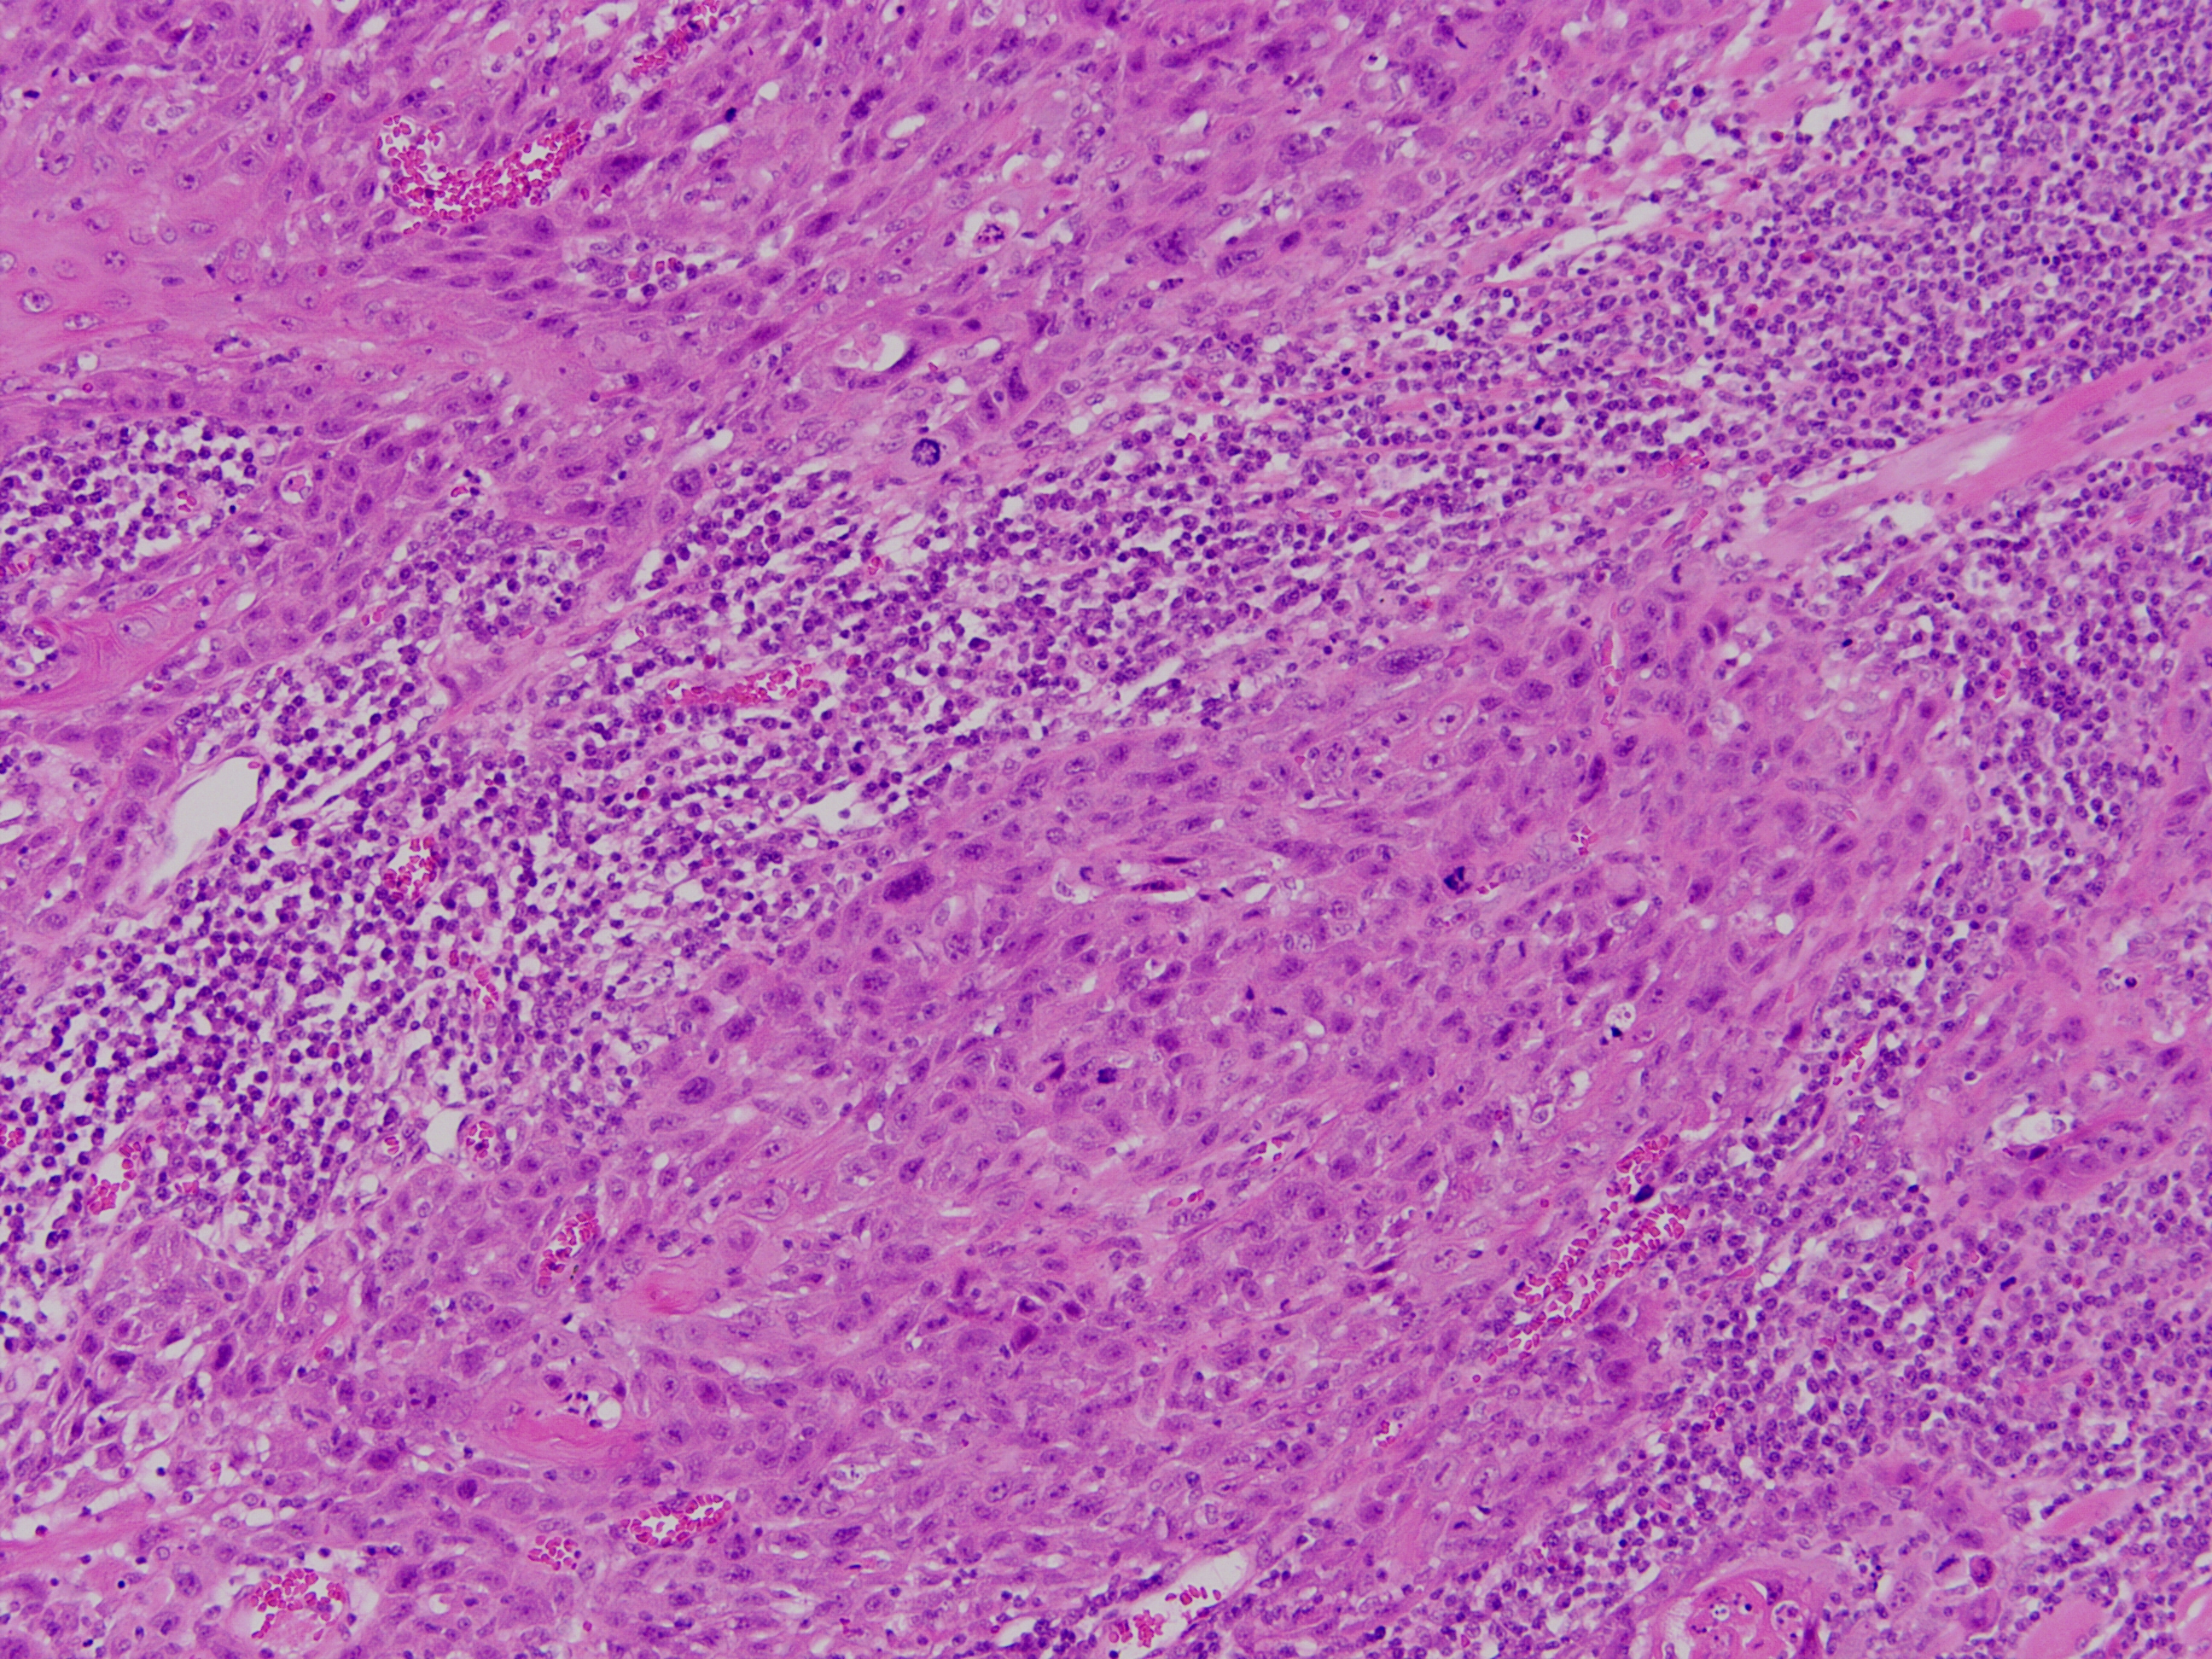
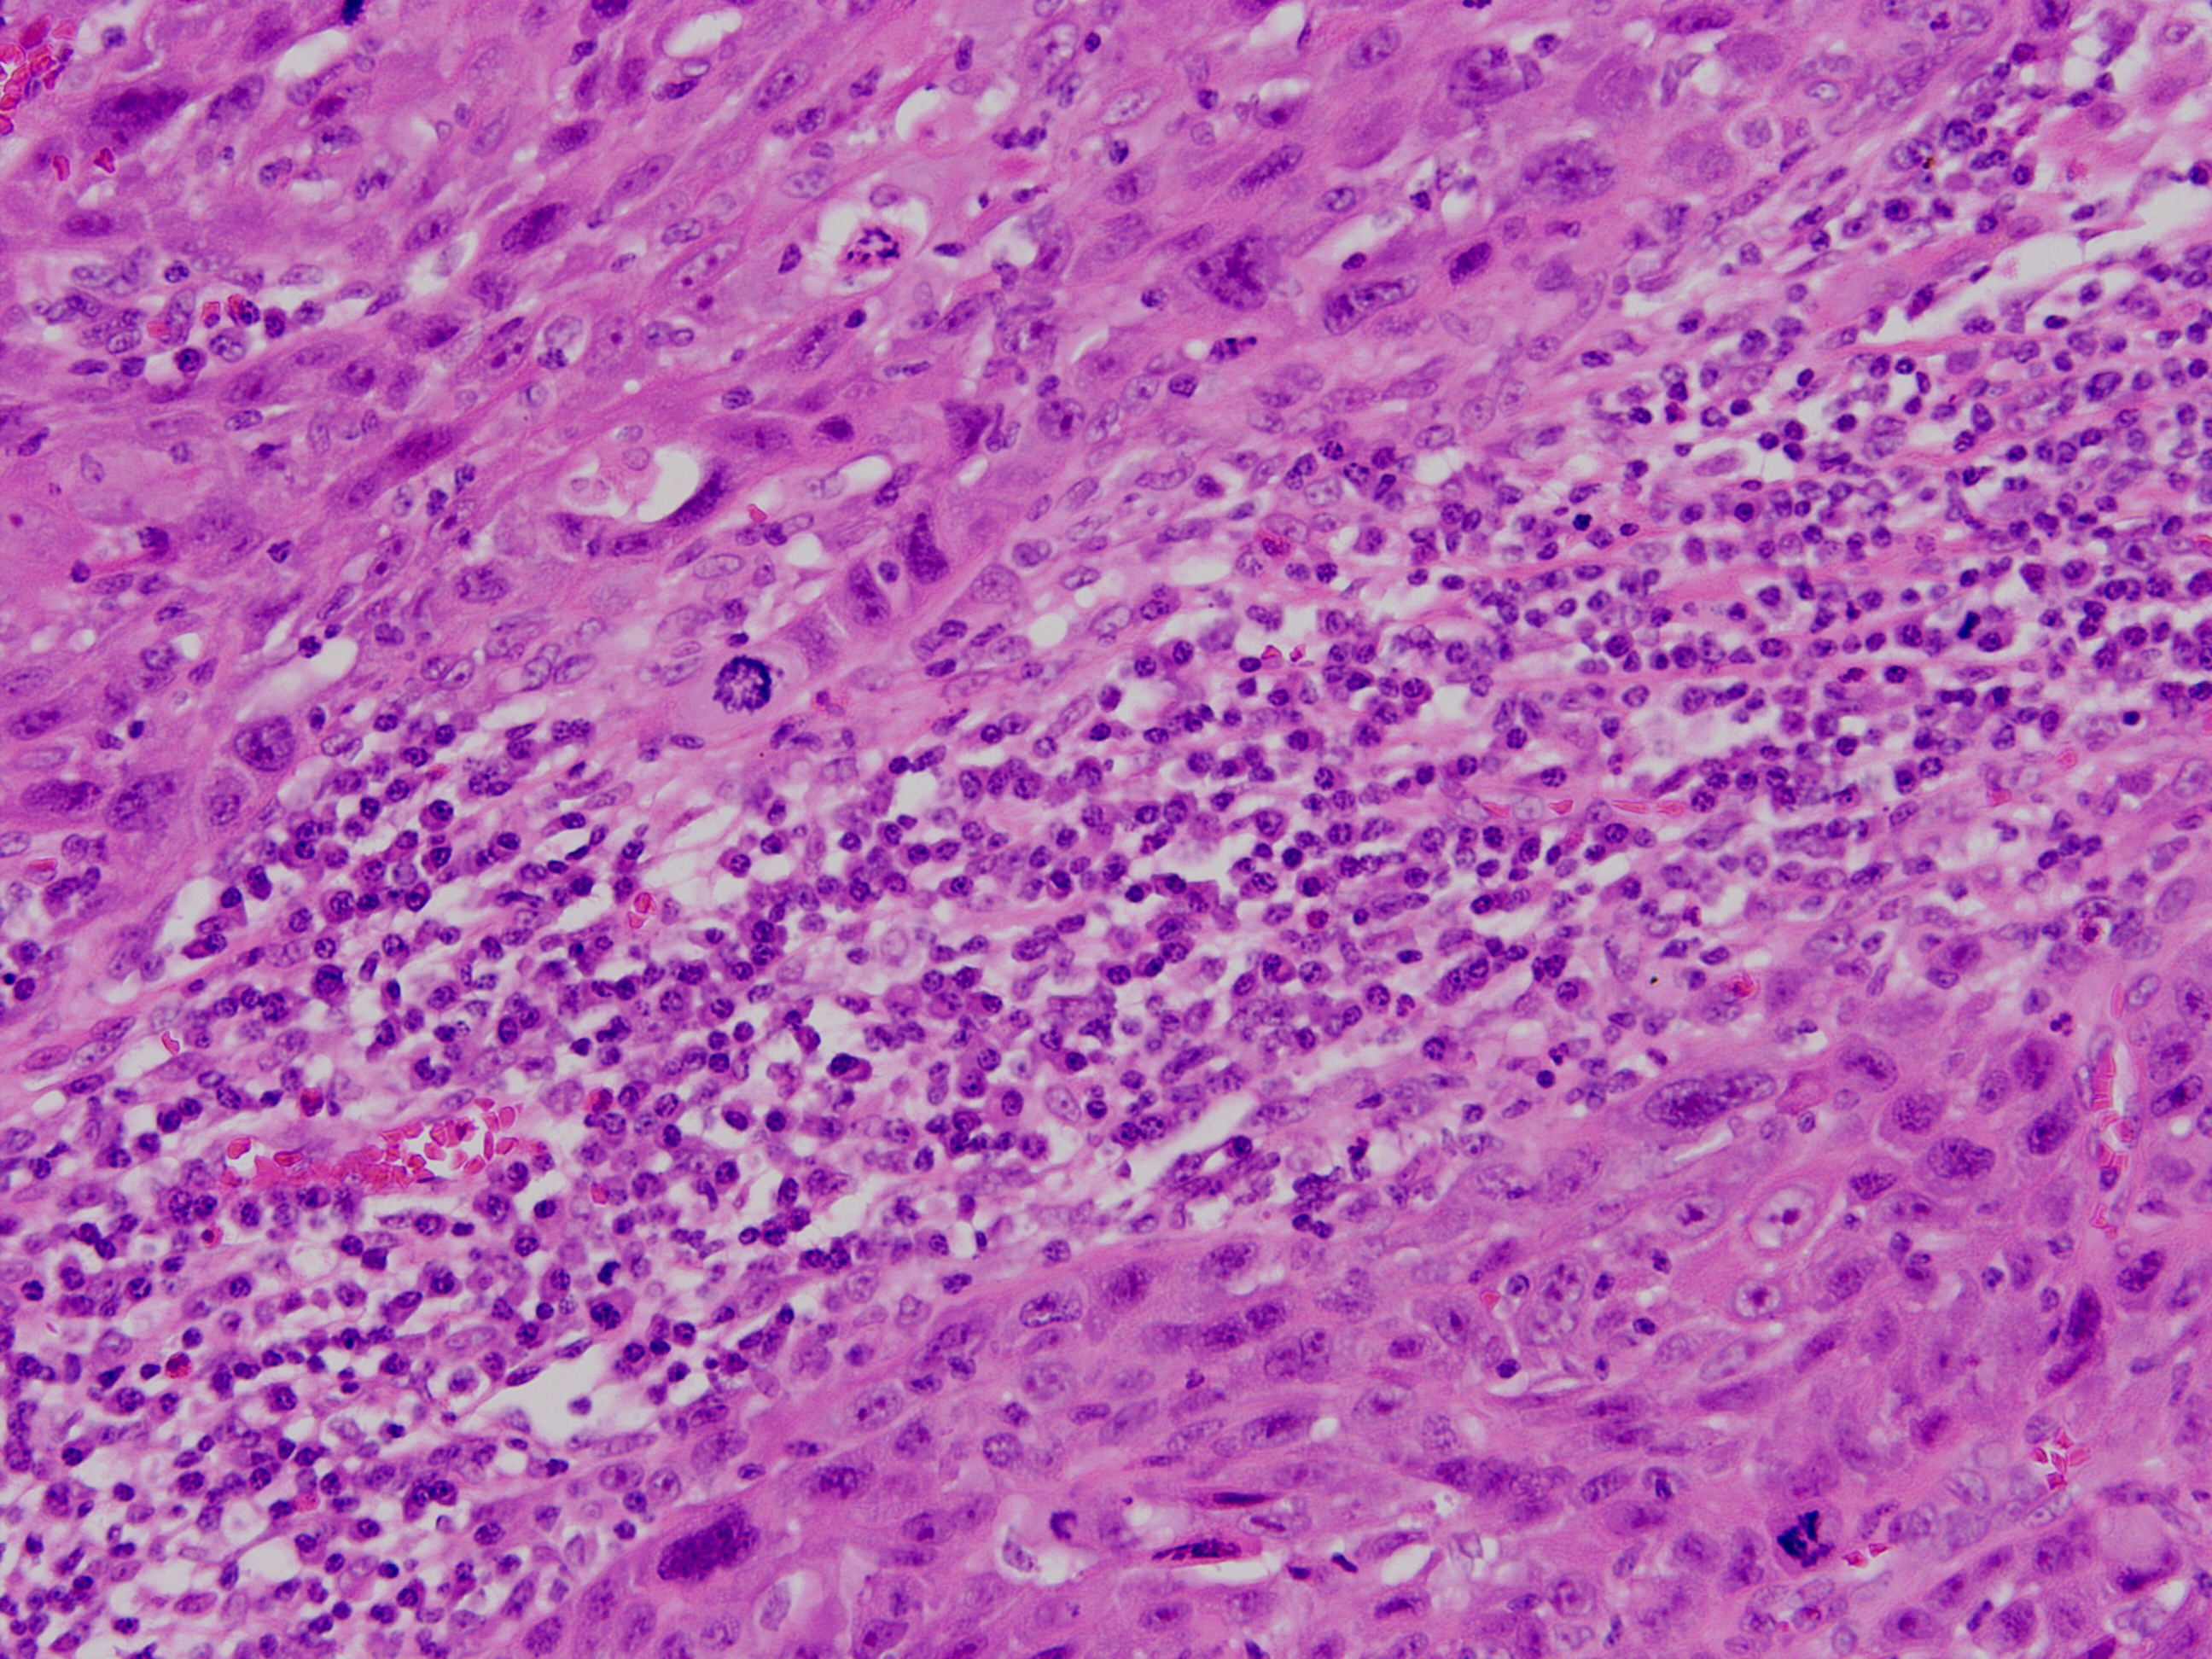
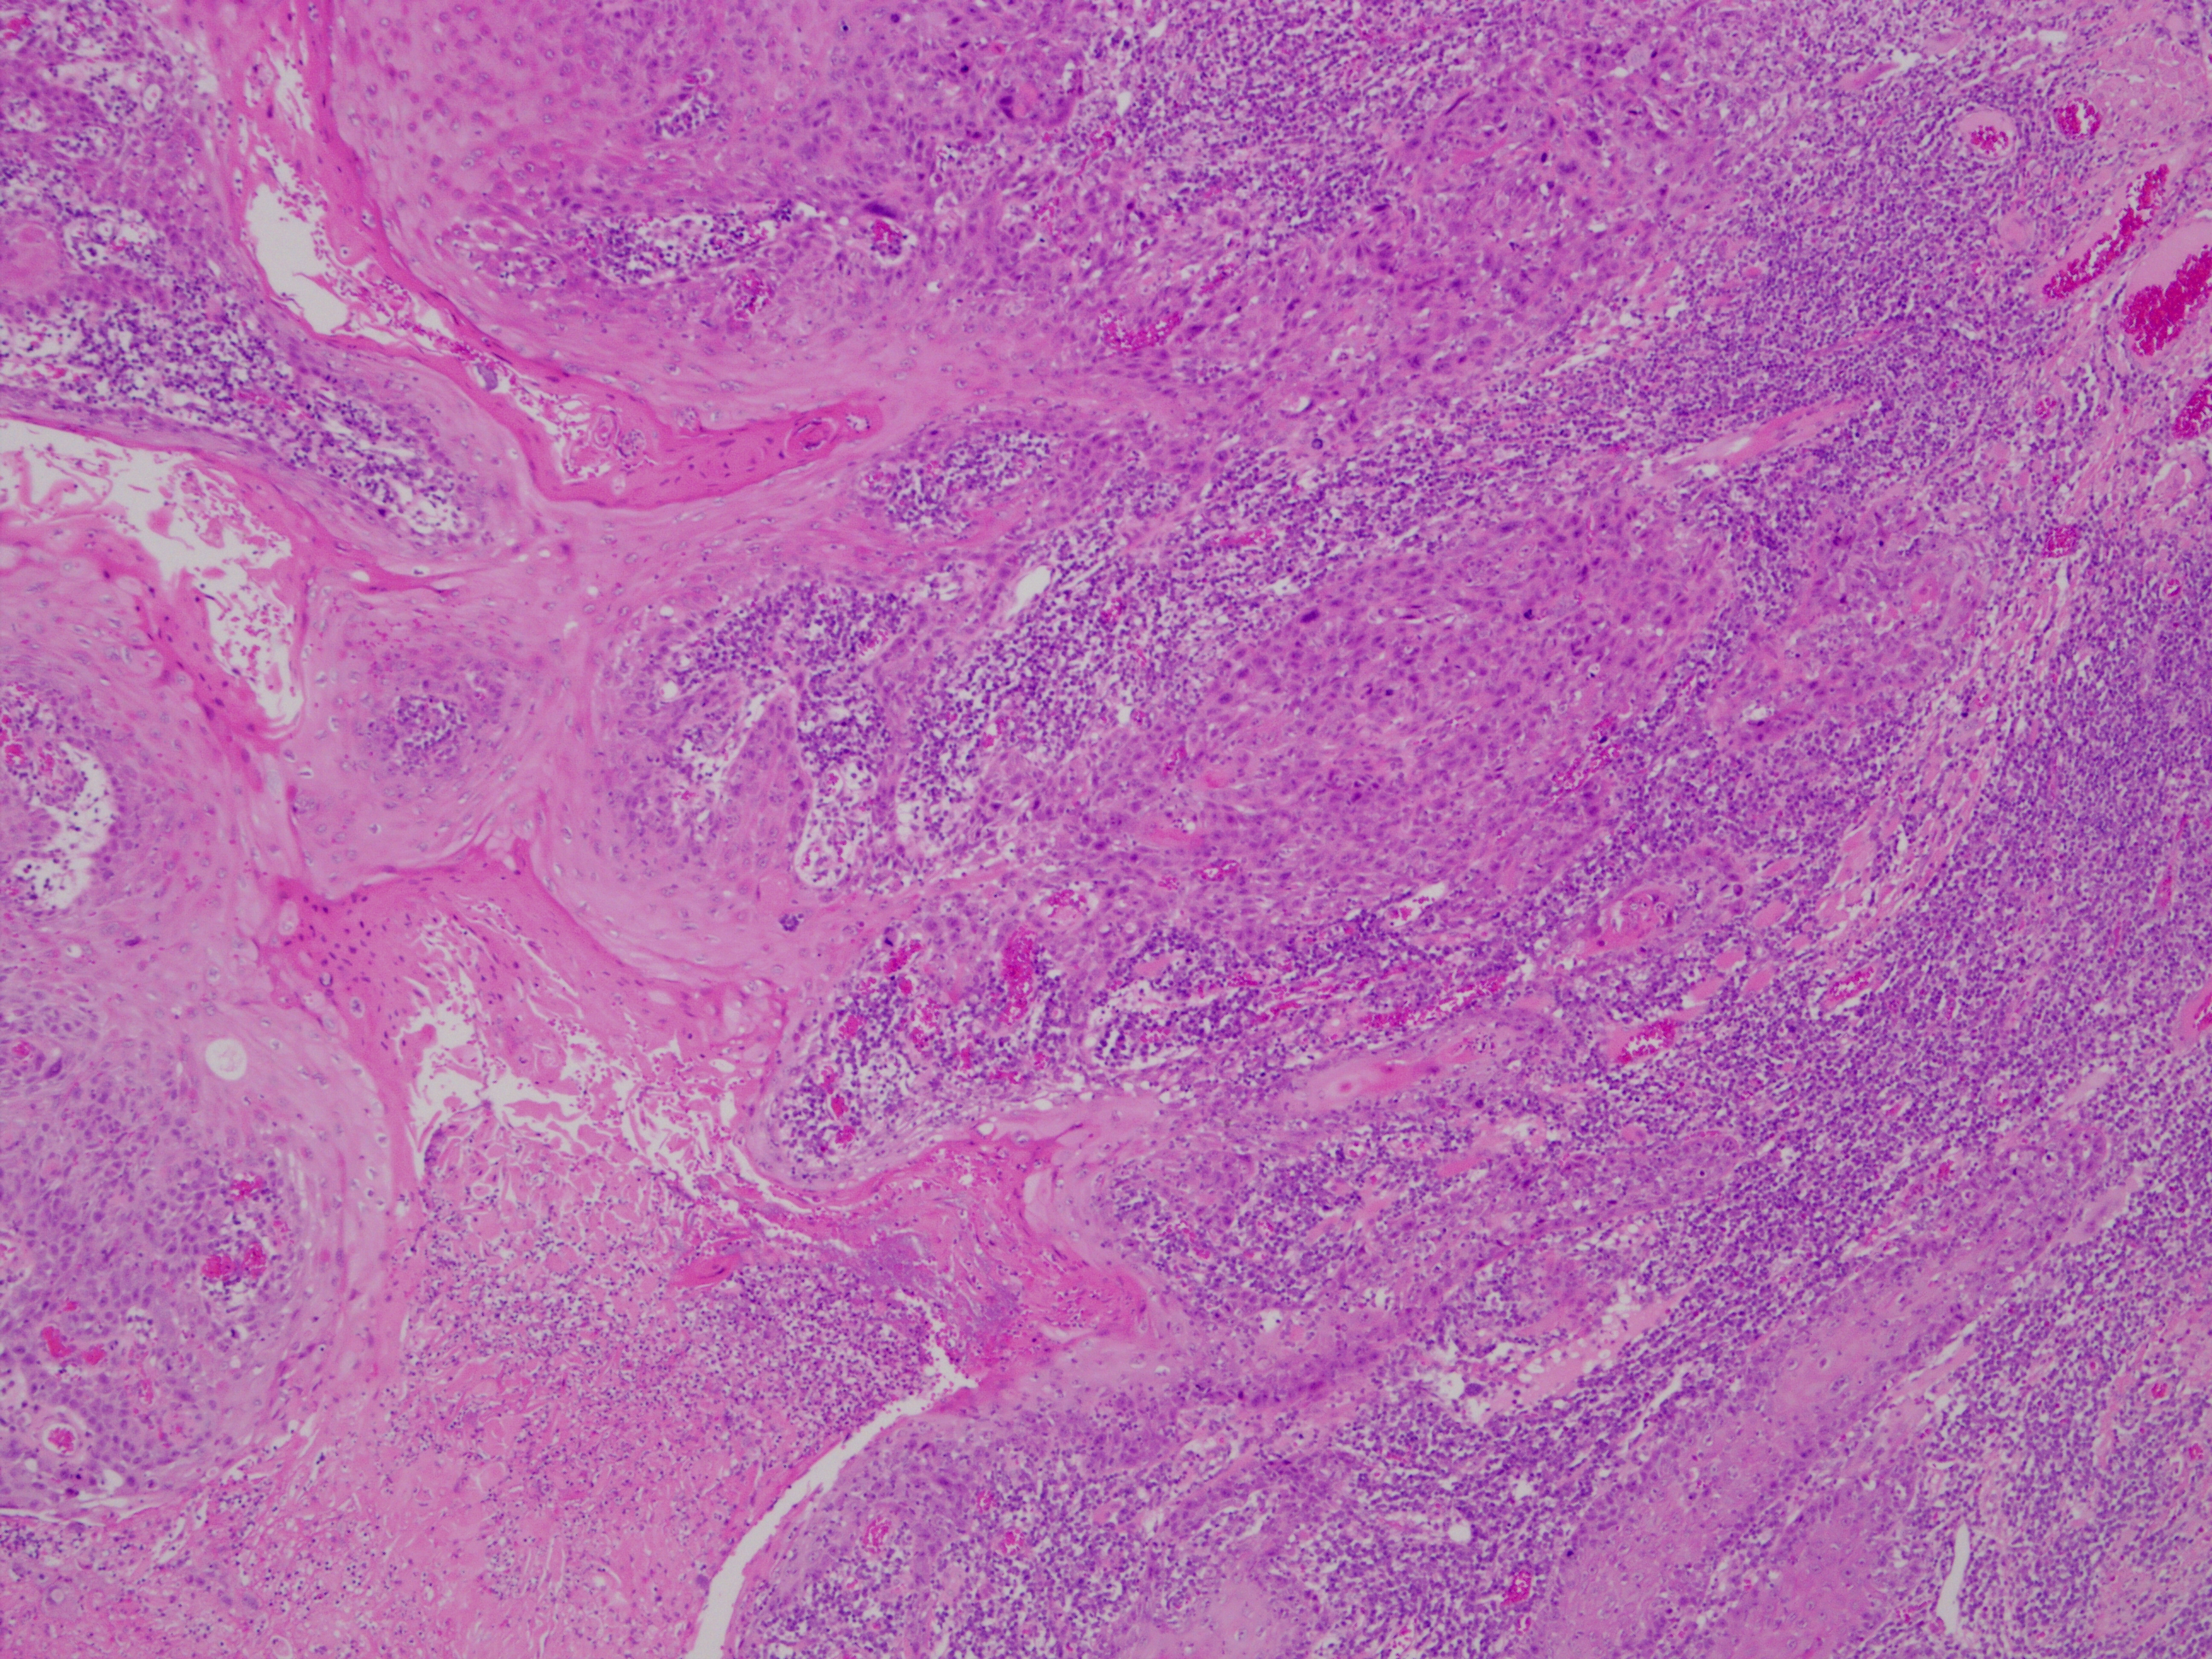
H&E-stained tissue from a patient who had surgery for a lesion of the tongue. The photos show the tumor core using 10x, 20x and 4x objectives, in that order.
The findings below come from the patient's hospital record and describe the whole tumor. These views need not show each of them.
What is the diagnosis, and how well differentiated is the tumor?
Squamous cell carcinoma, moderately differentiated.
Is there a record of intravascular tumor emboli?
No, none was recorded.
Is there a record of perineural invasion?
No, none was recorded.
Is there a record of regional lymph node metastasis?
Yes.
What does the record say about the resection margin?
Negative.